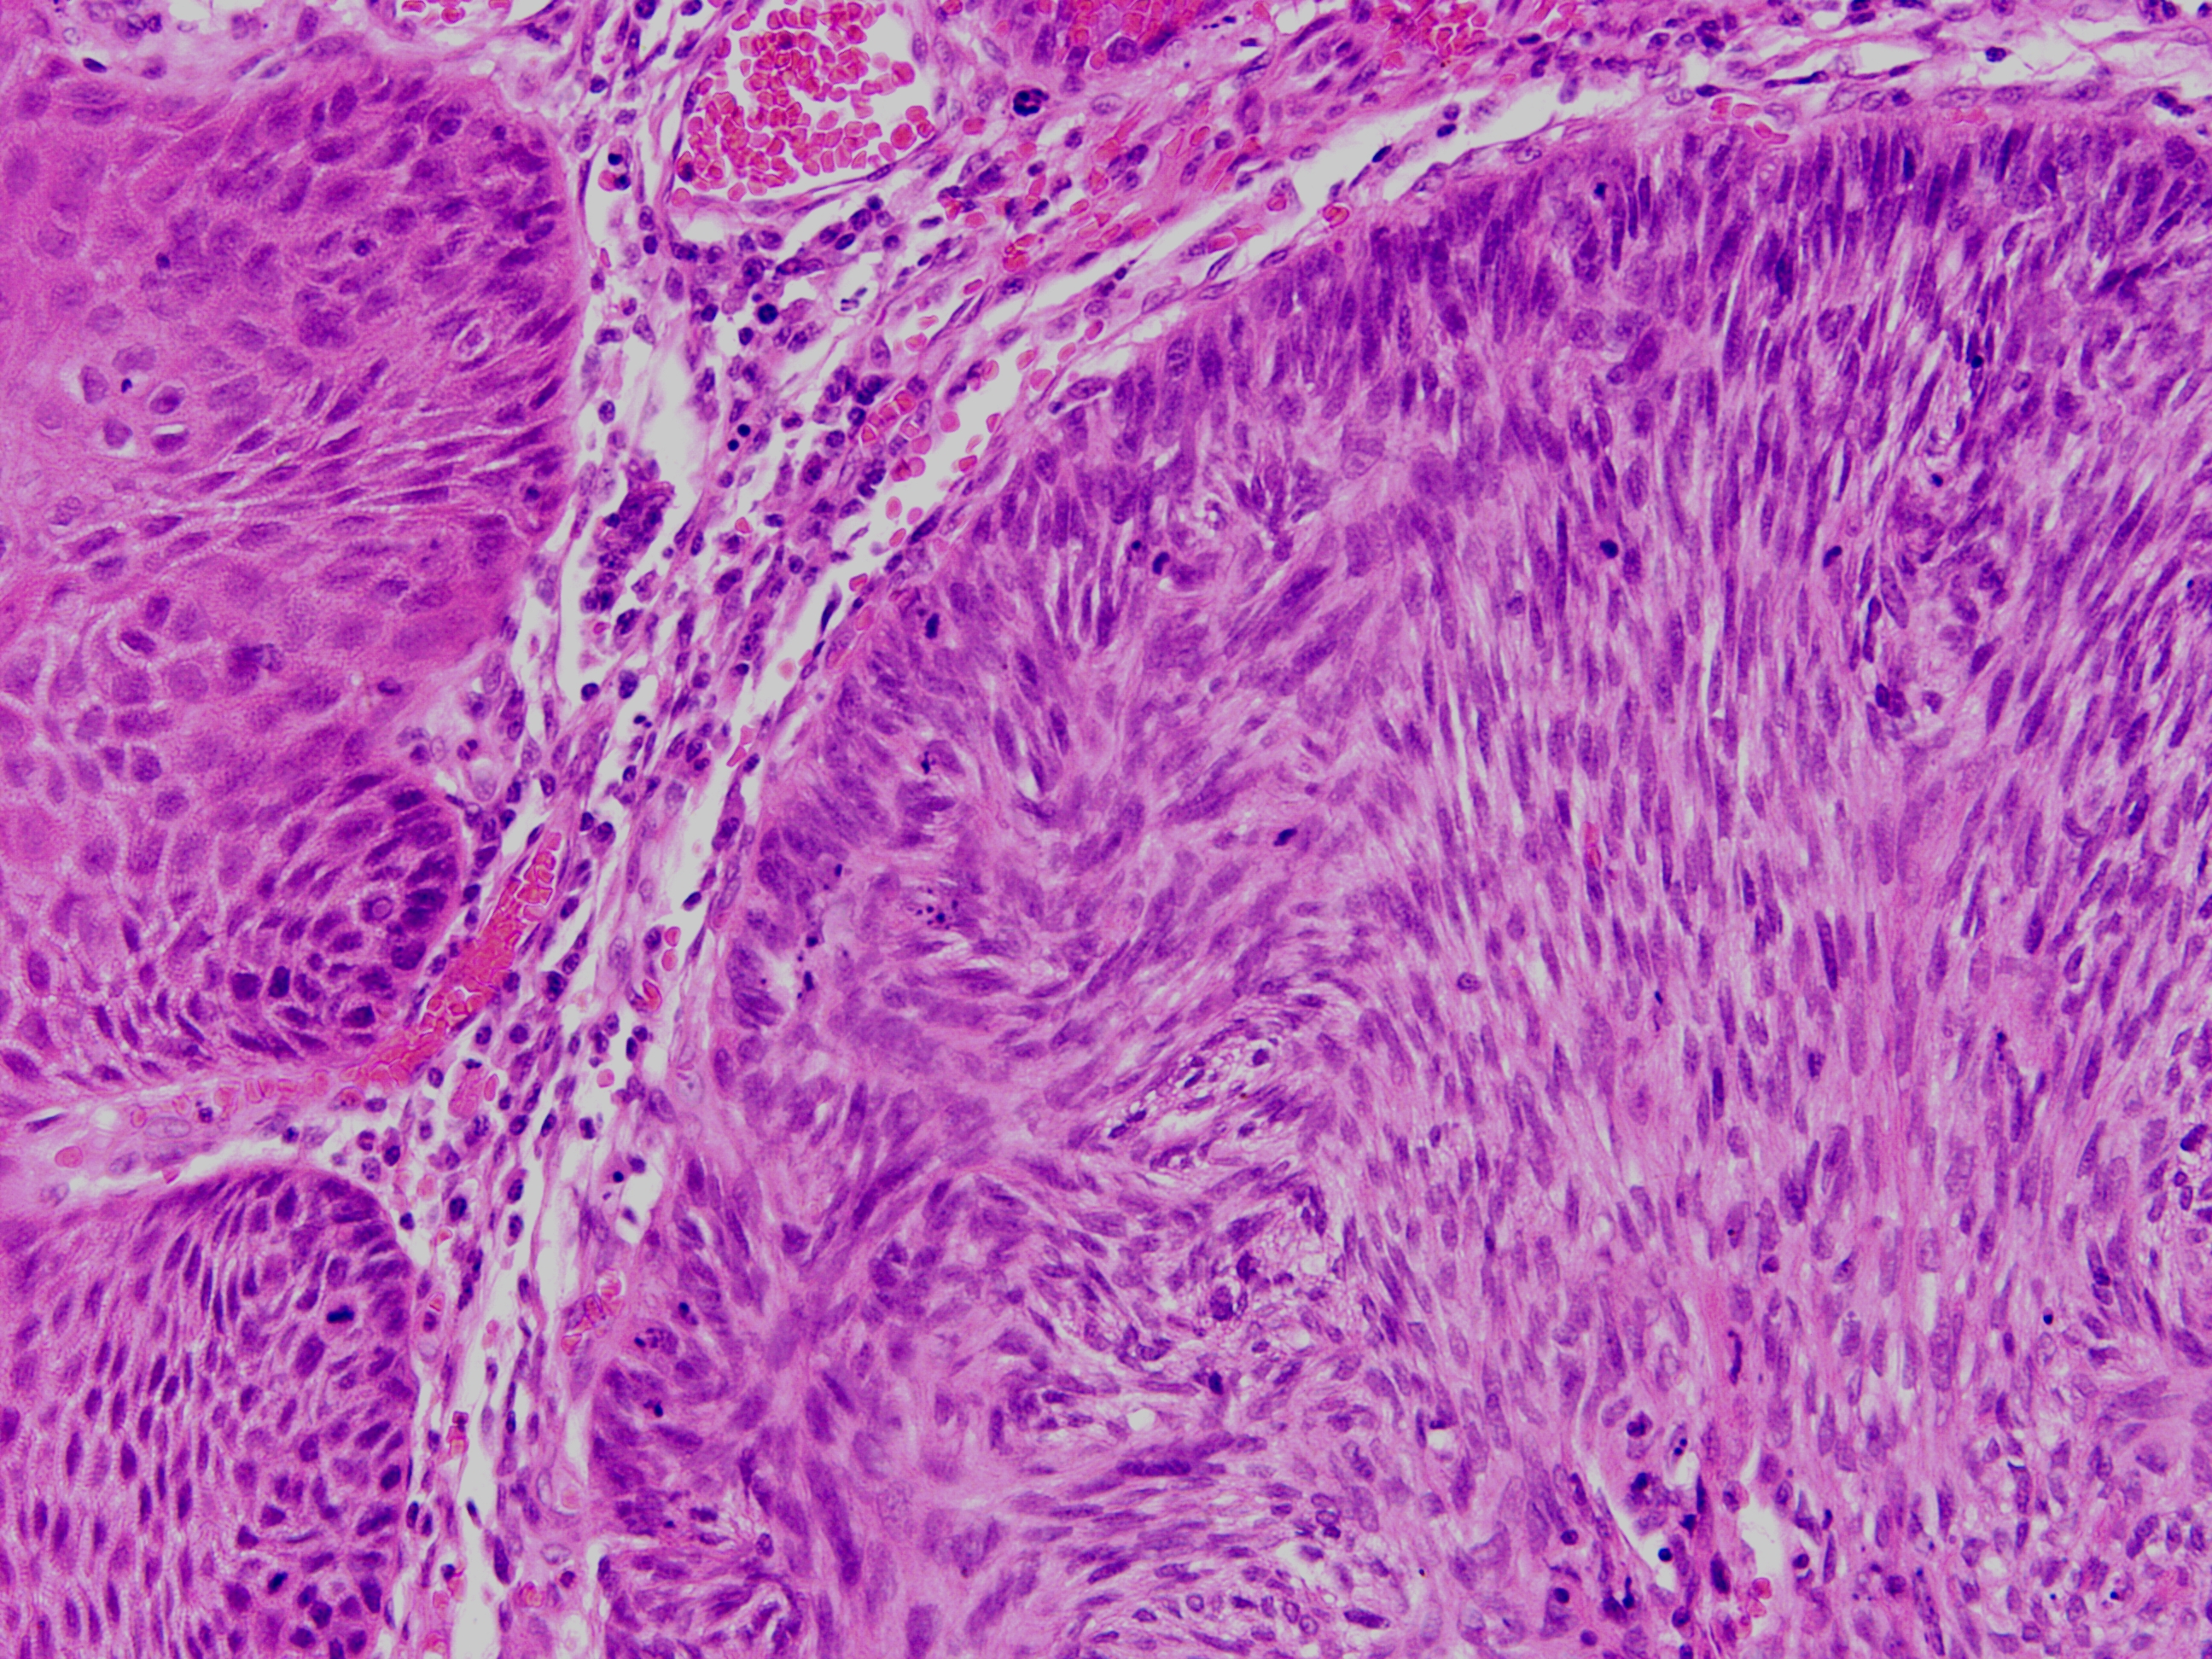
Above: ×200.
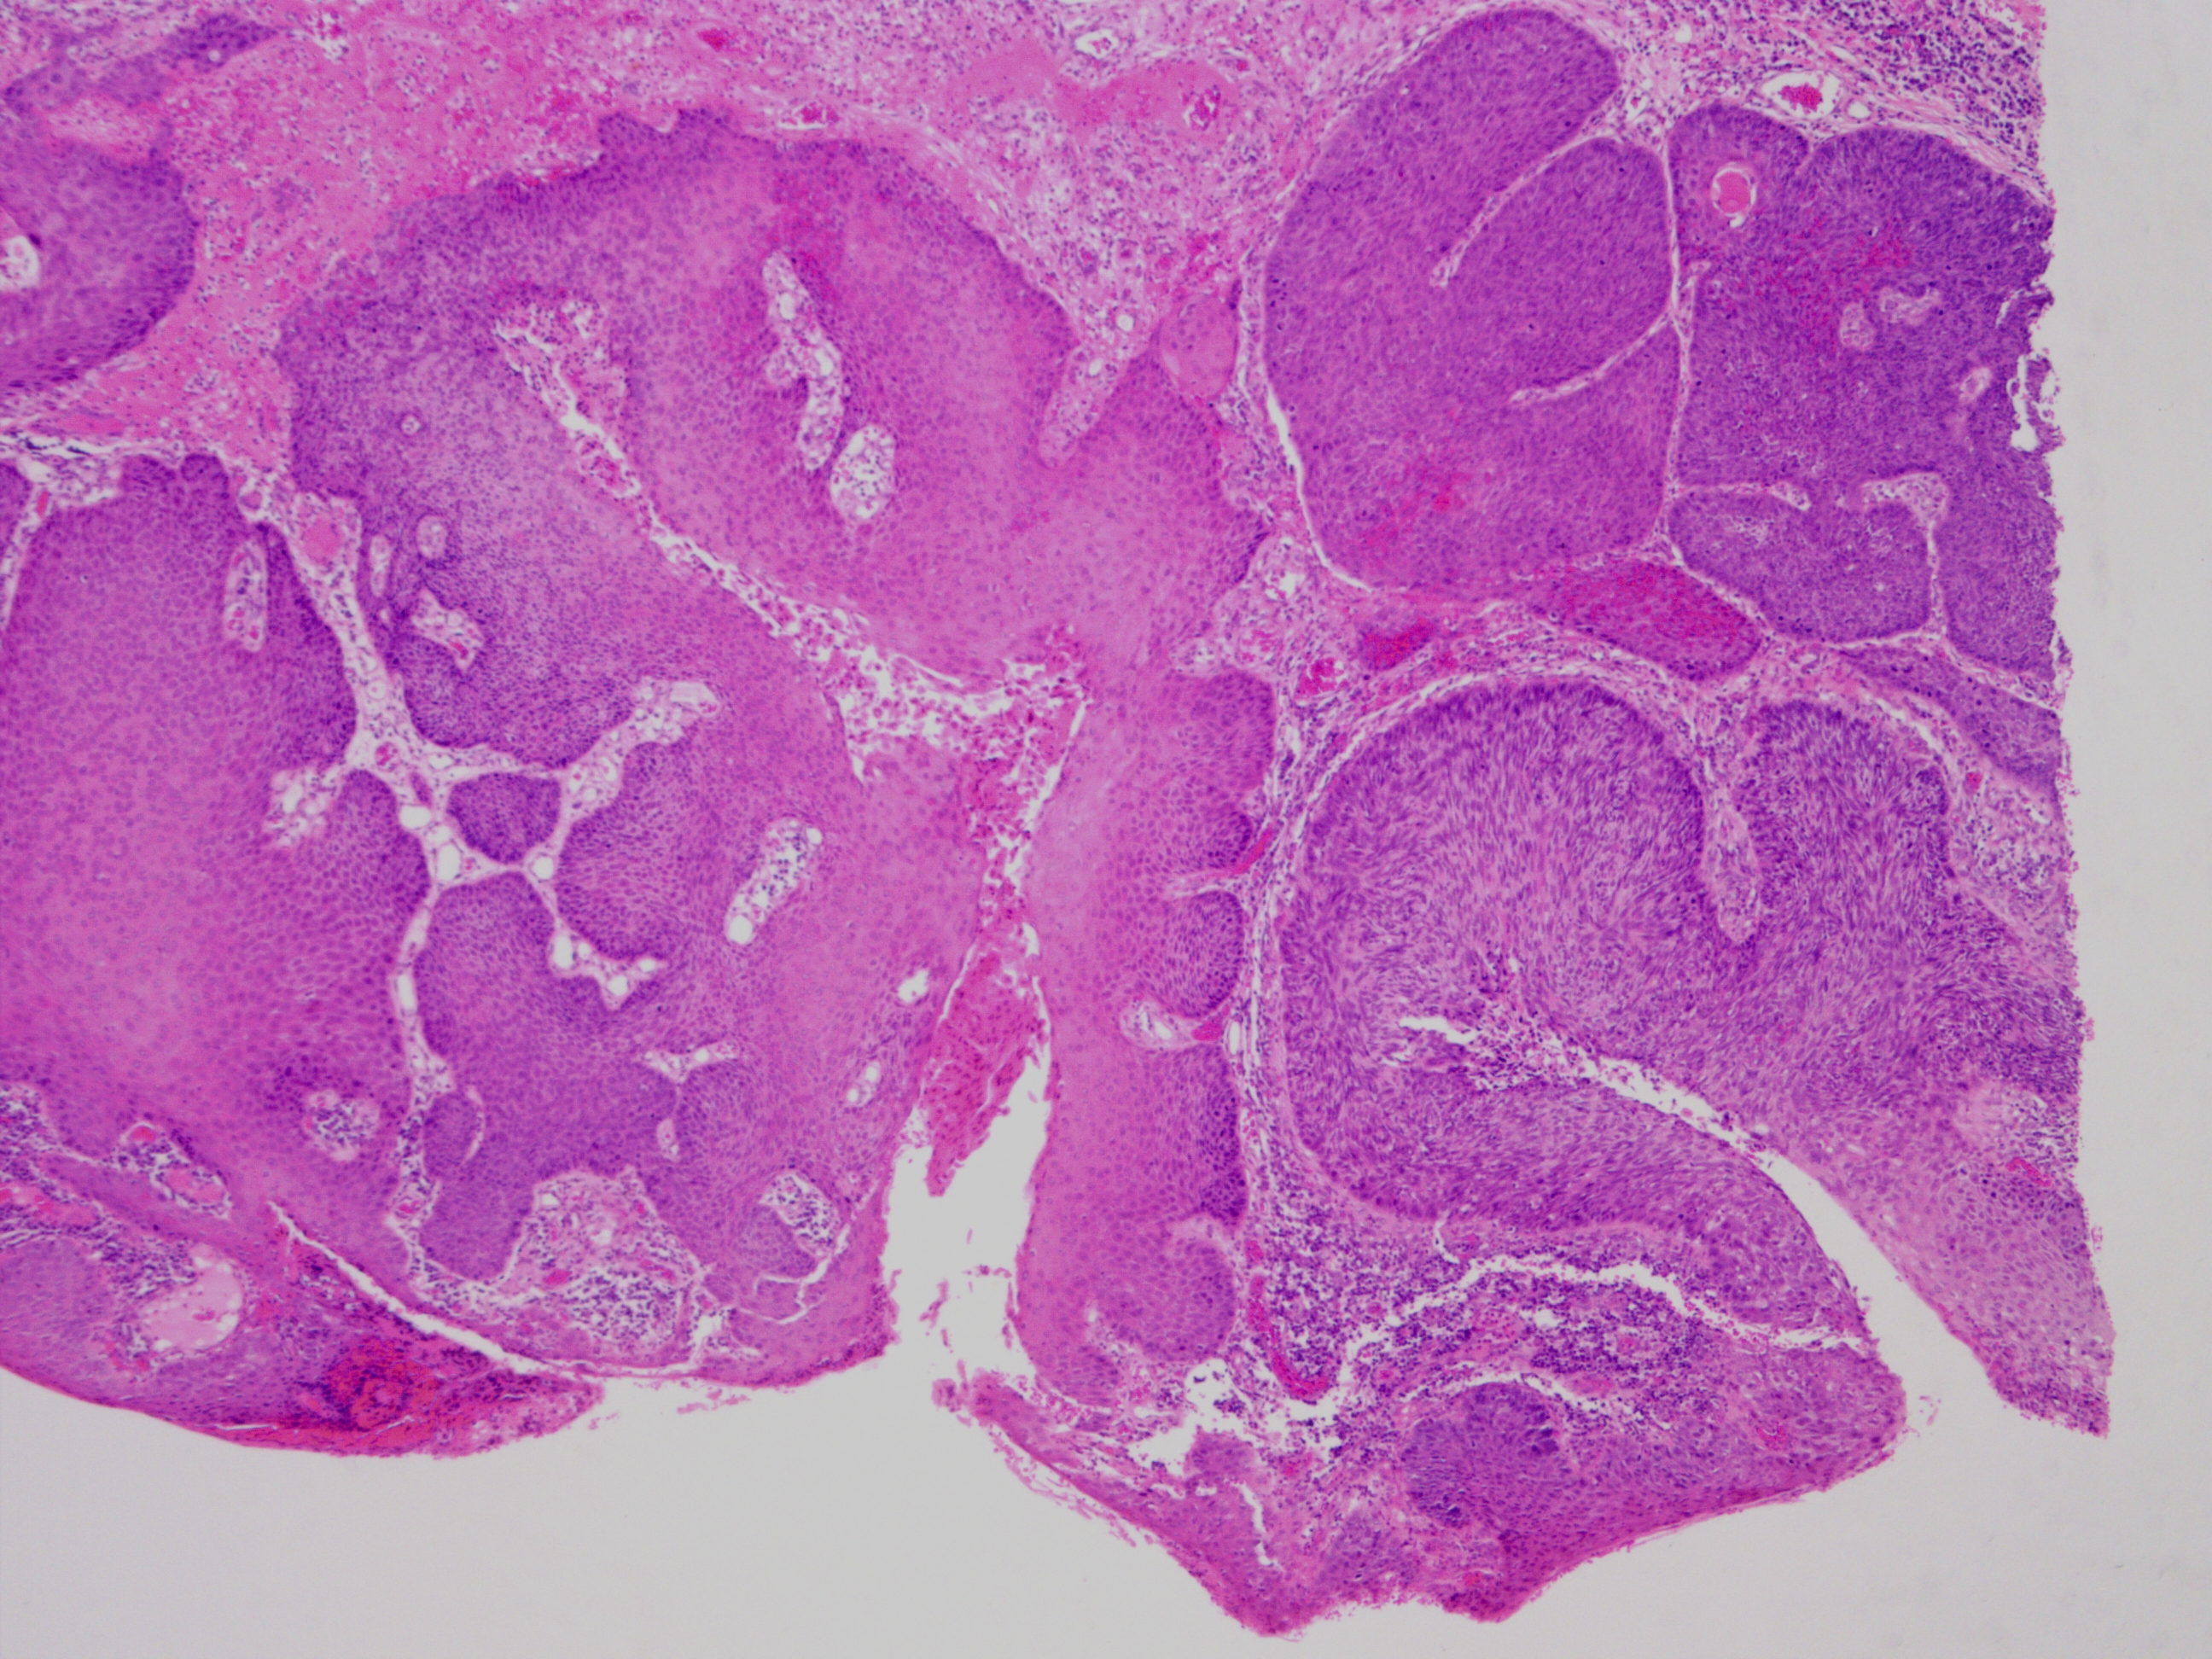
Above: ×40.
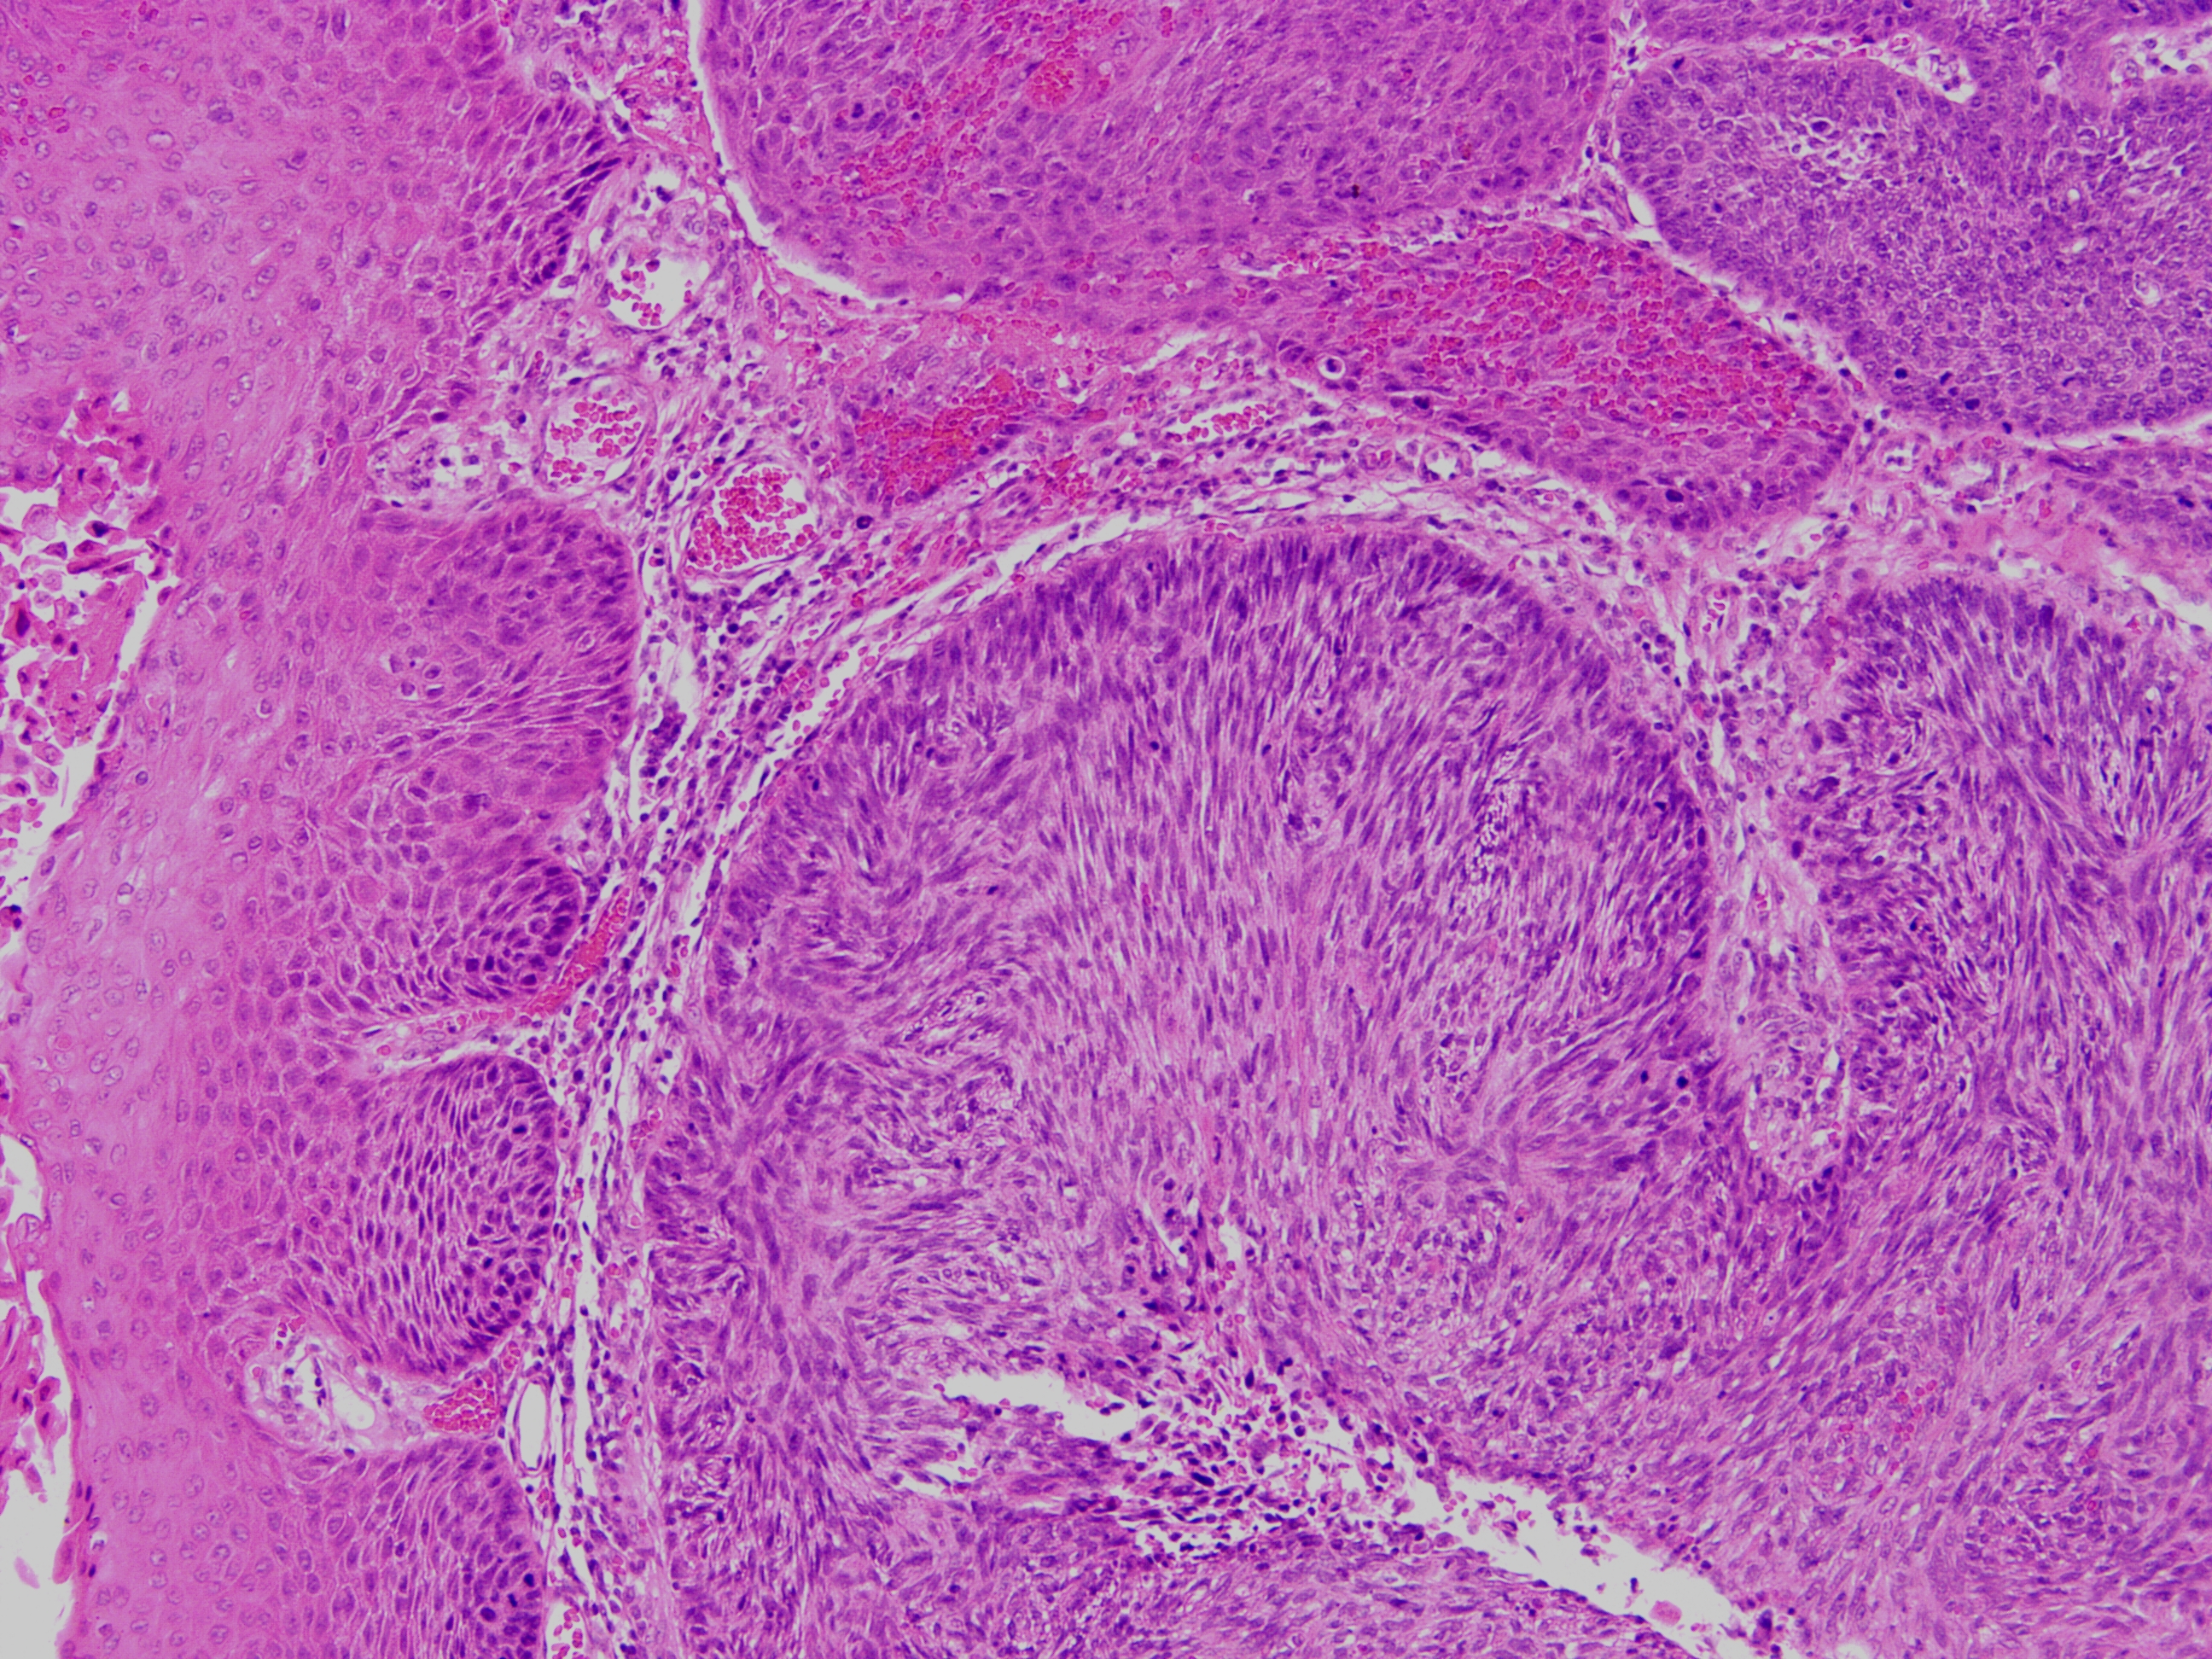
Above: ×100.
Hematoxylin and eosin section from the tongue, with the tumor core photographed through the microscope.
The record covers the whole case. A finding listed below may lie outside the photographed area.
Diagnosis: oral squamous cell carcinoma
Histologic grade: well differentiated
Perineural invasion: none recorded
Vascular invasion: none recorded
Regional lymph node metastasis: none recorded
Resection margin: negative